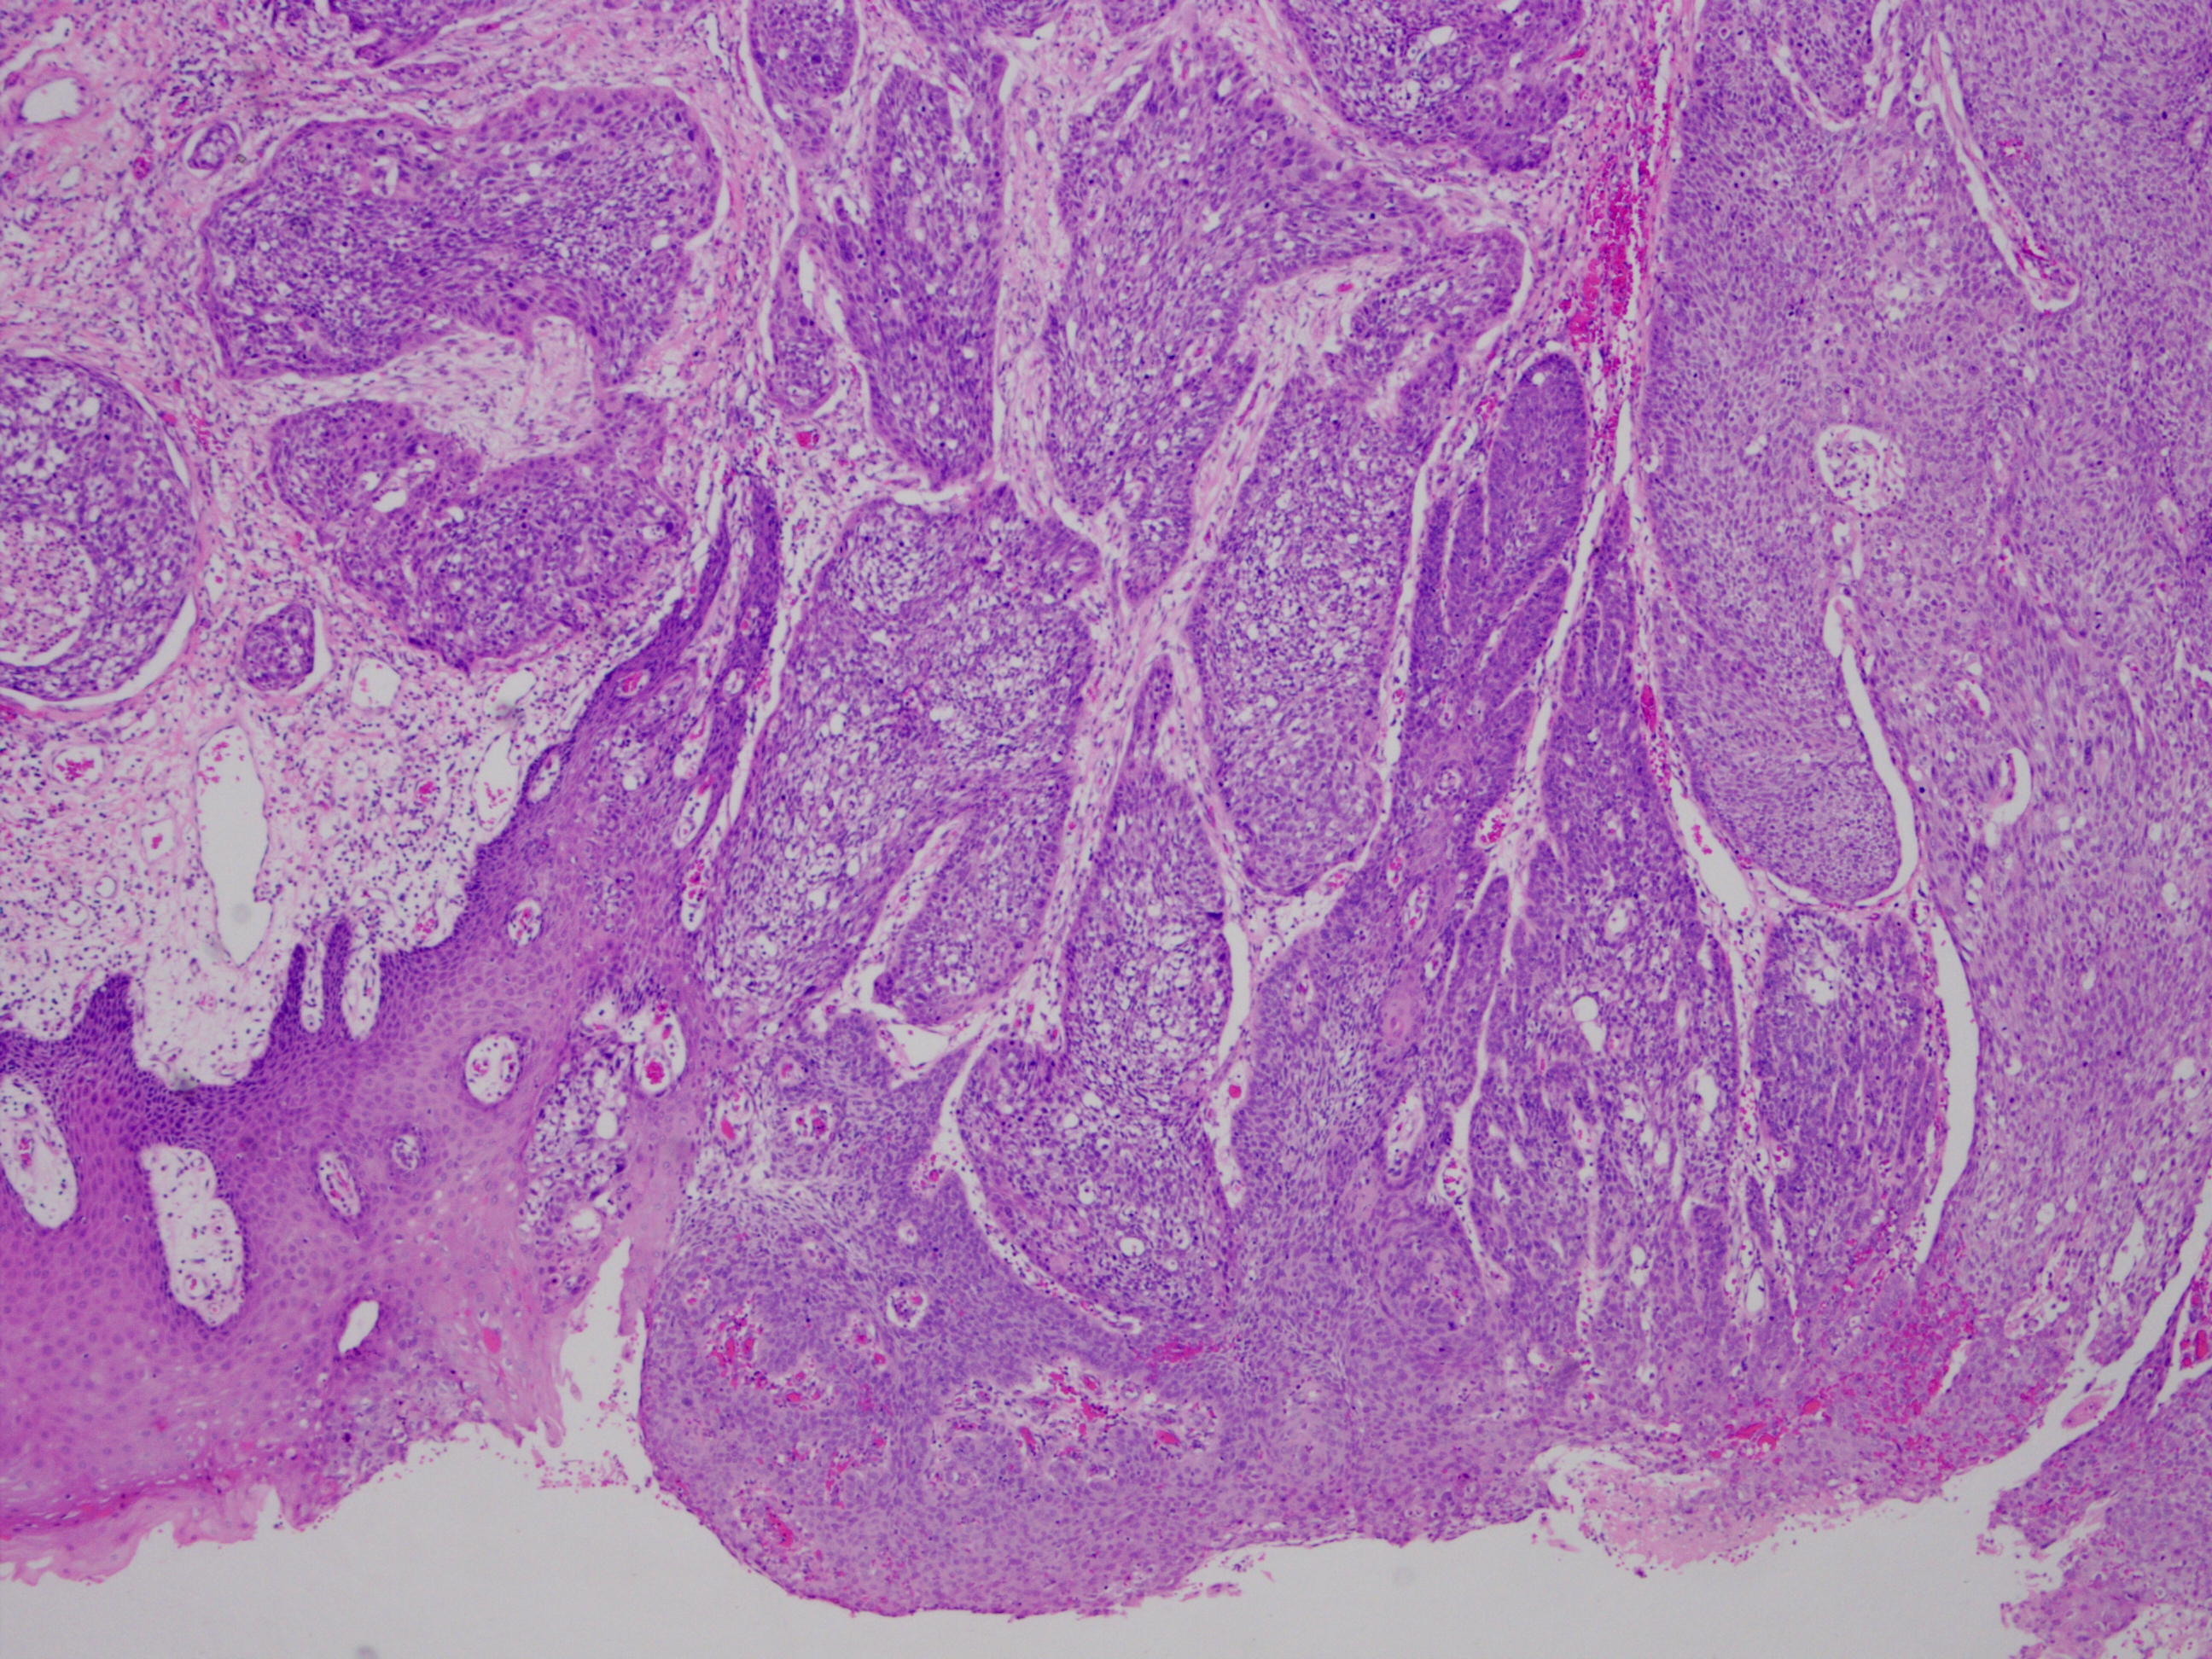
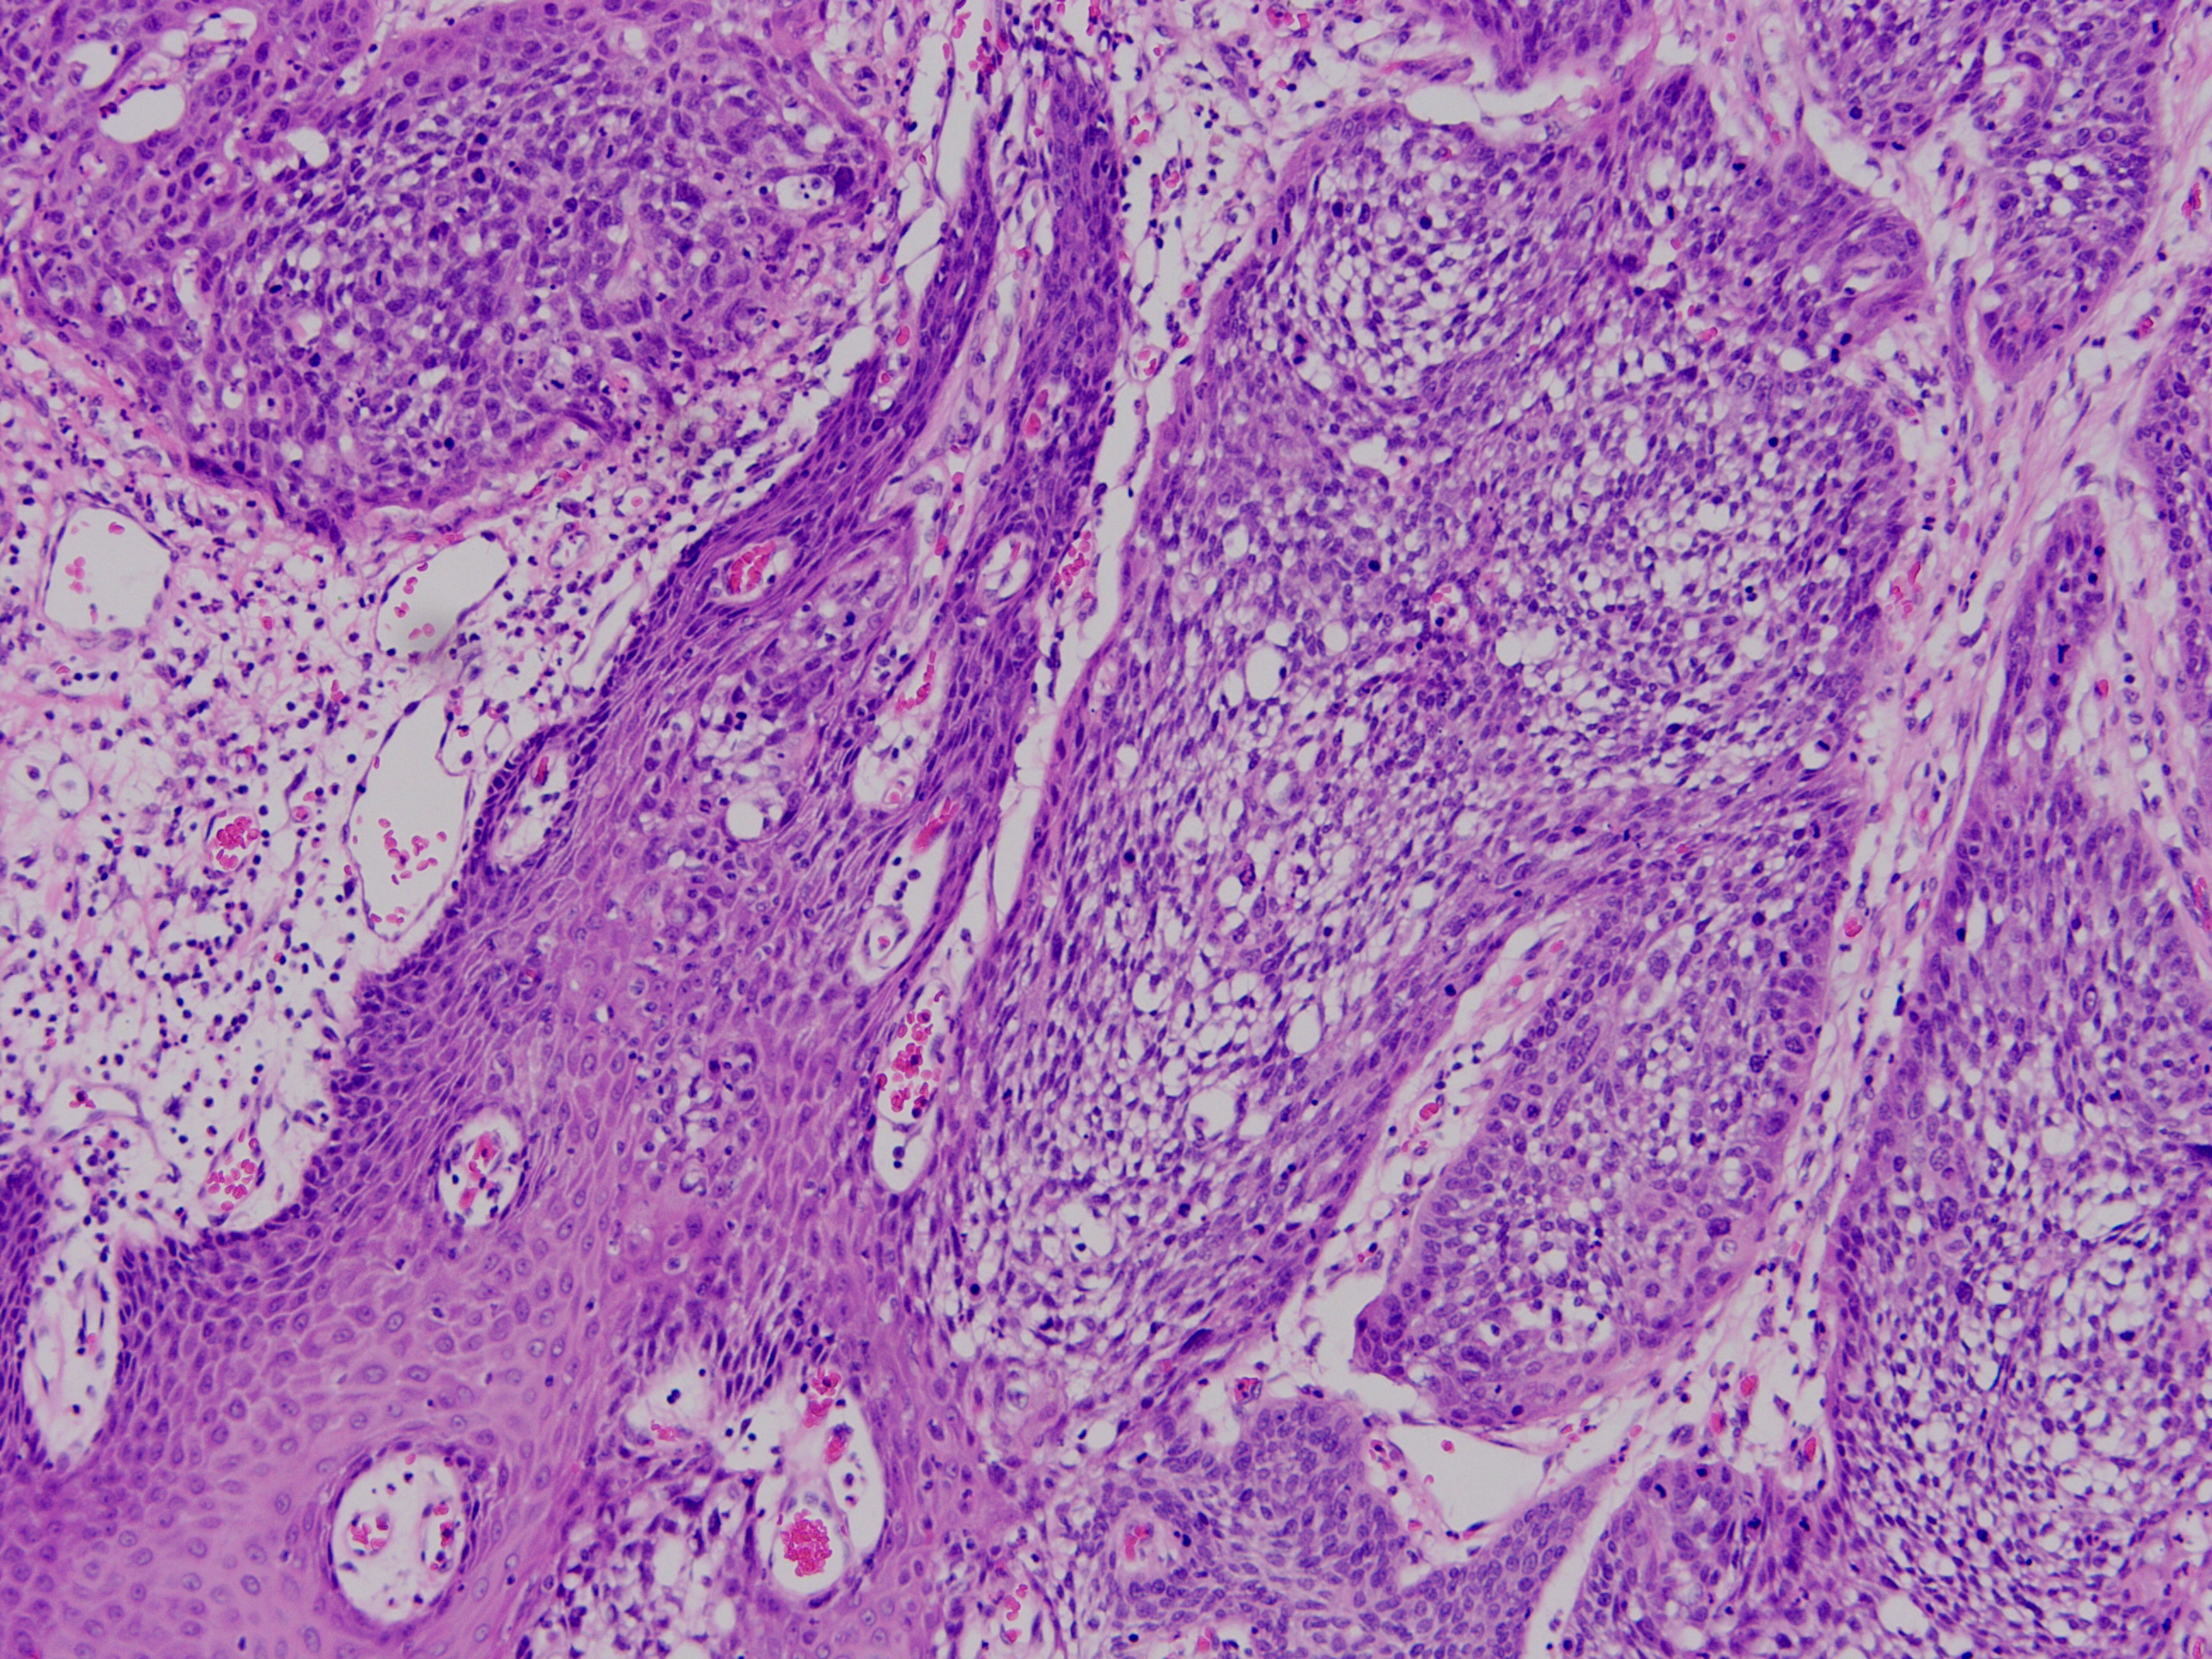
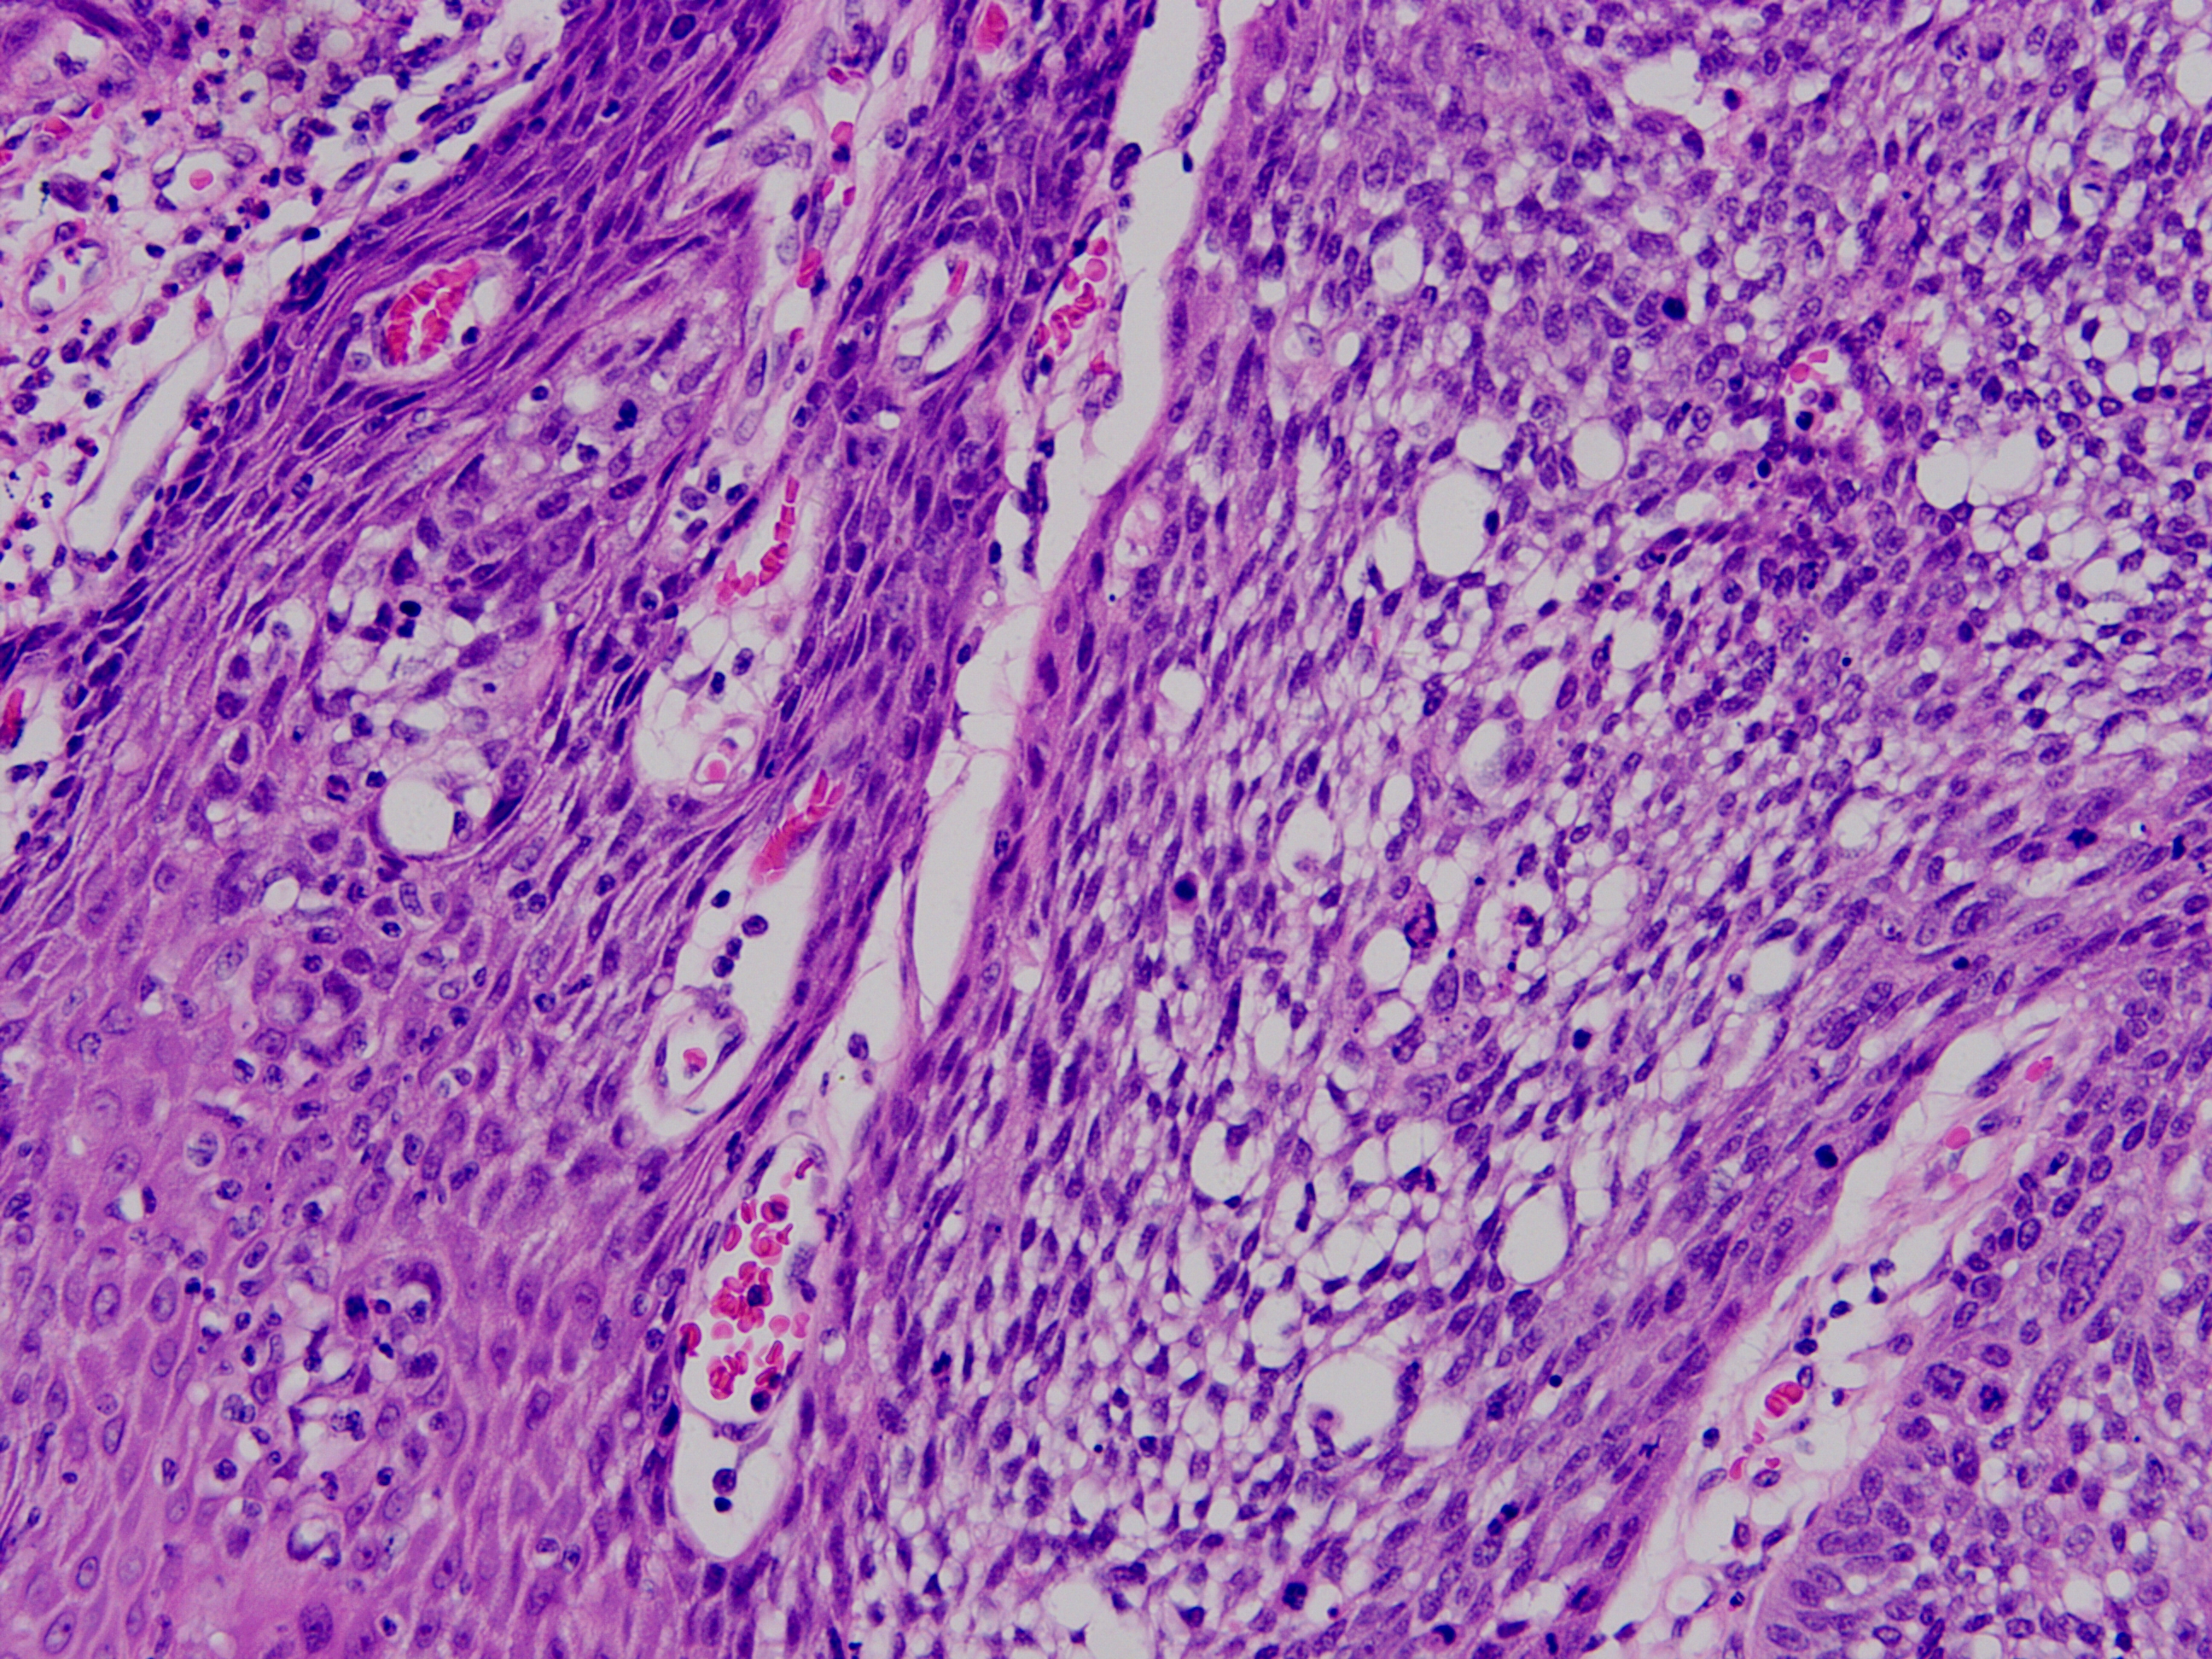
Histology of a lesion of the tongue (H&E). The pathologist photographed the lesion at ×40, ×100 and ×200, in that order.
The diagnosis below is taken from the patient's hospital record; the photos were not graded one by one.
Pathology gave a diagnosis of moderately differentiated squamous cell carcinoma of the tongue.